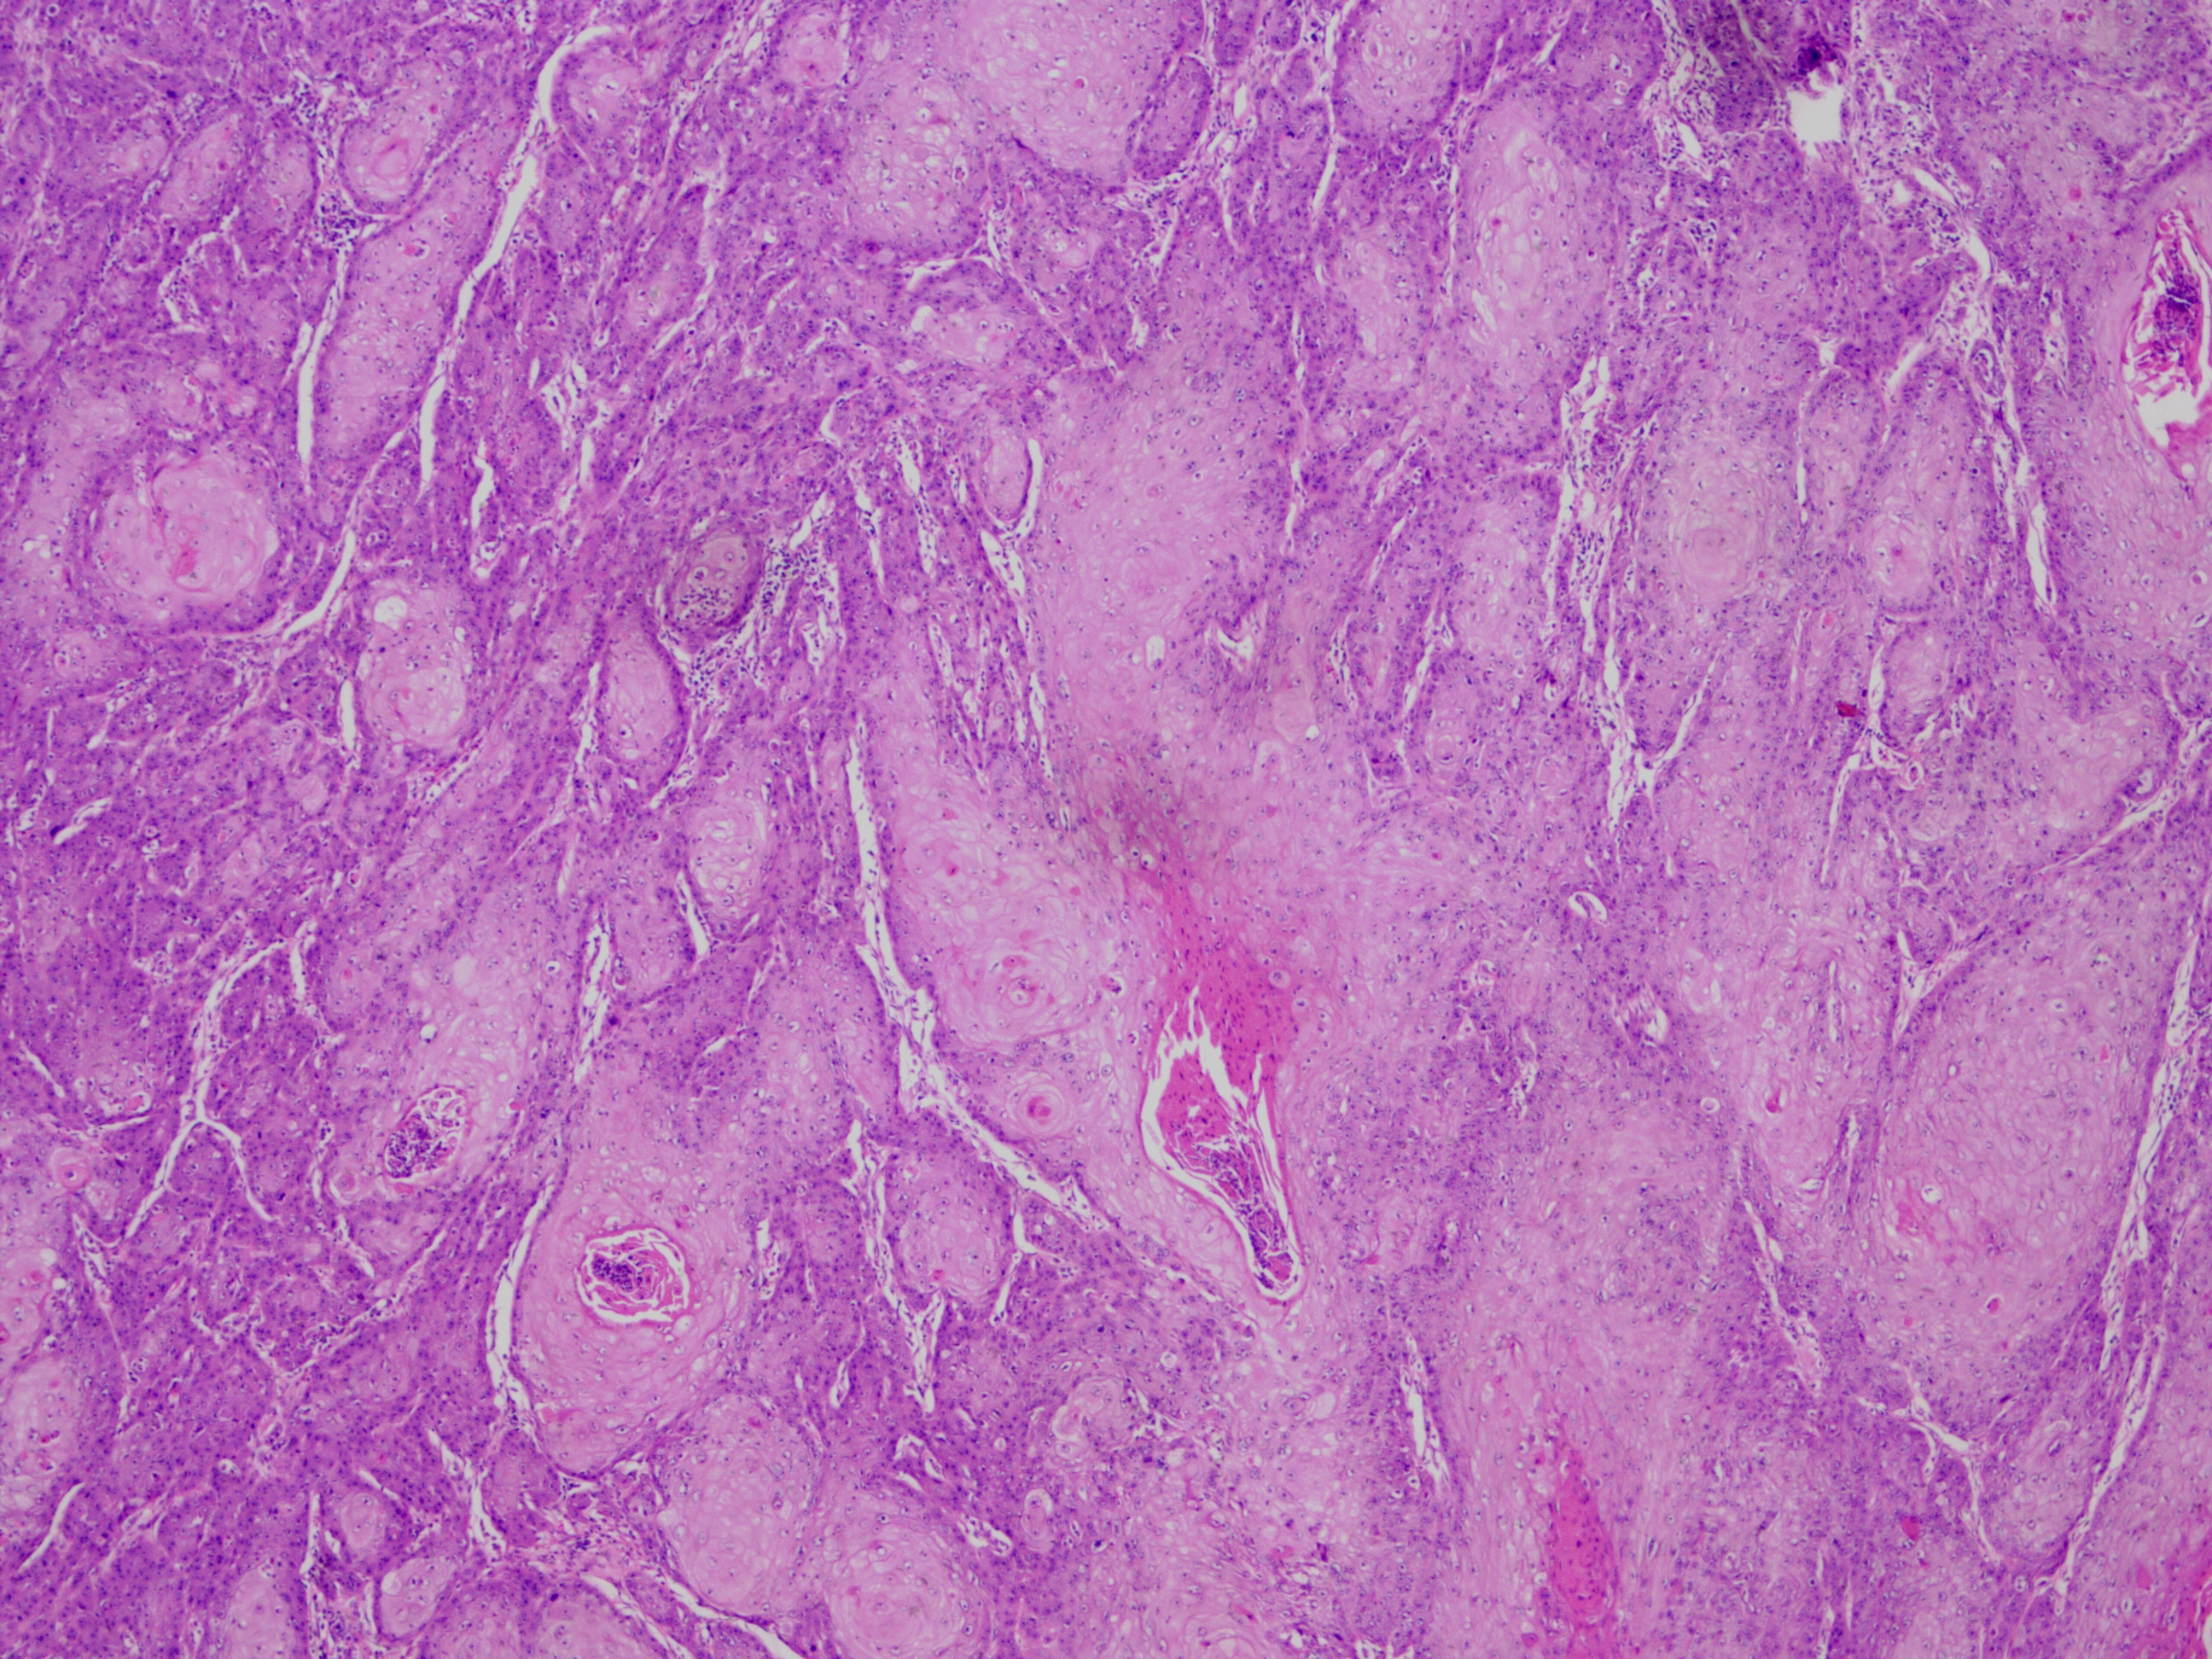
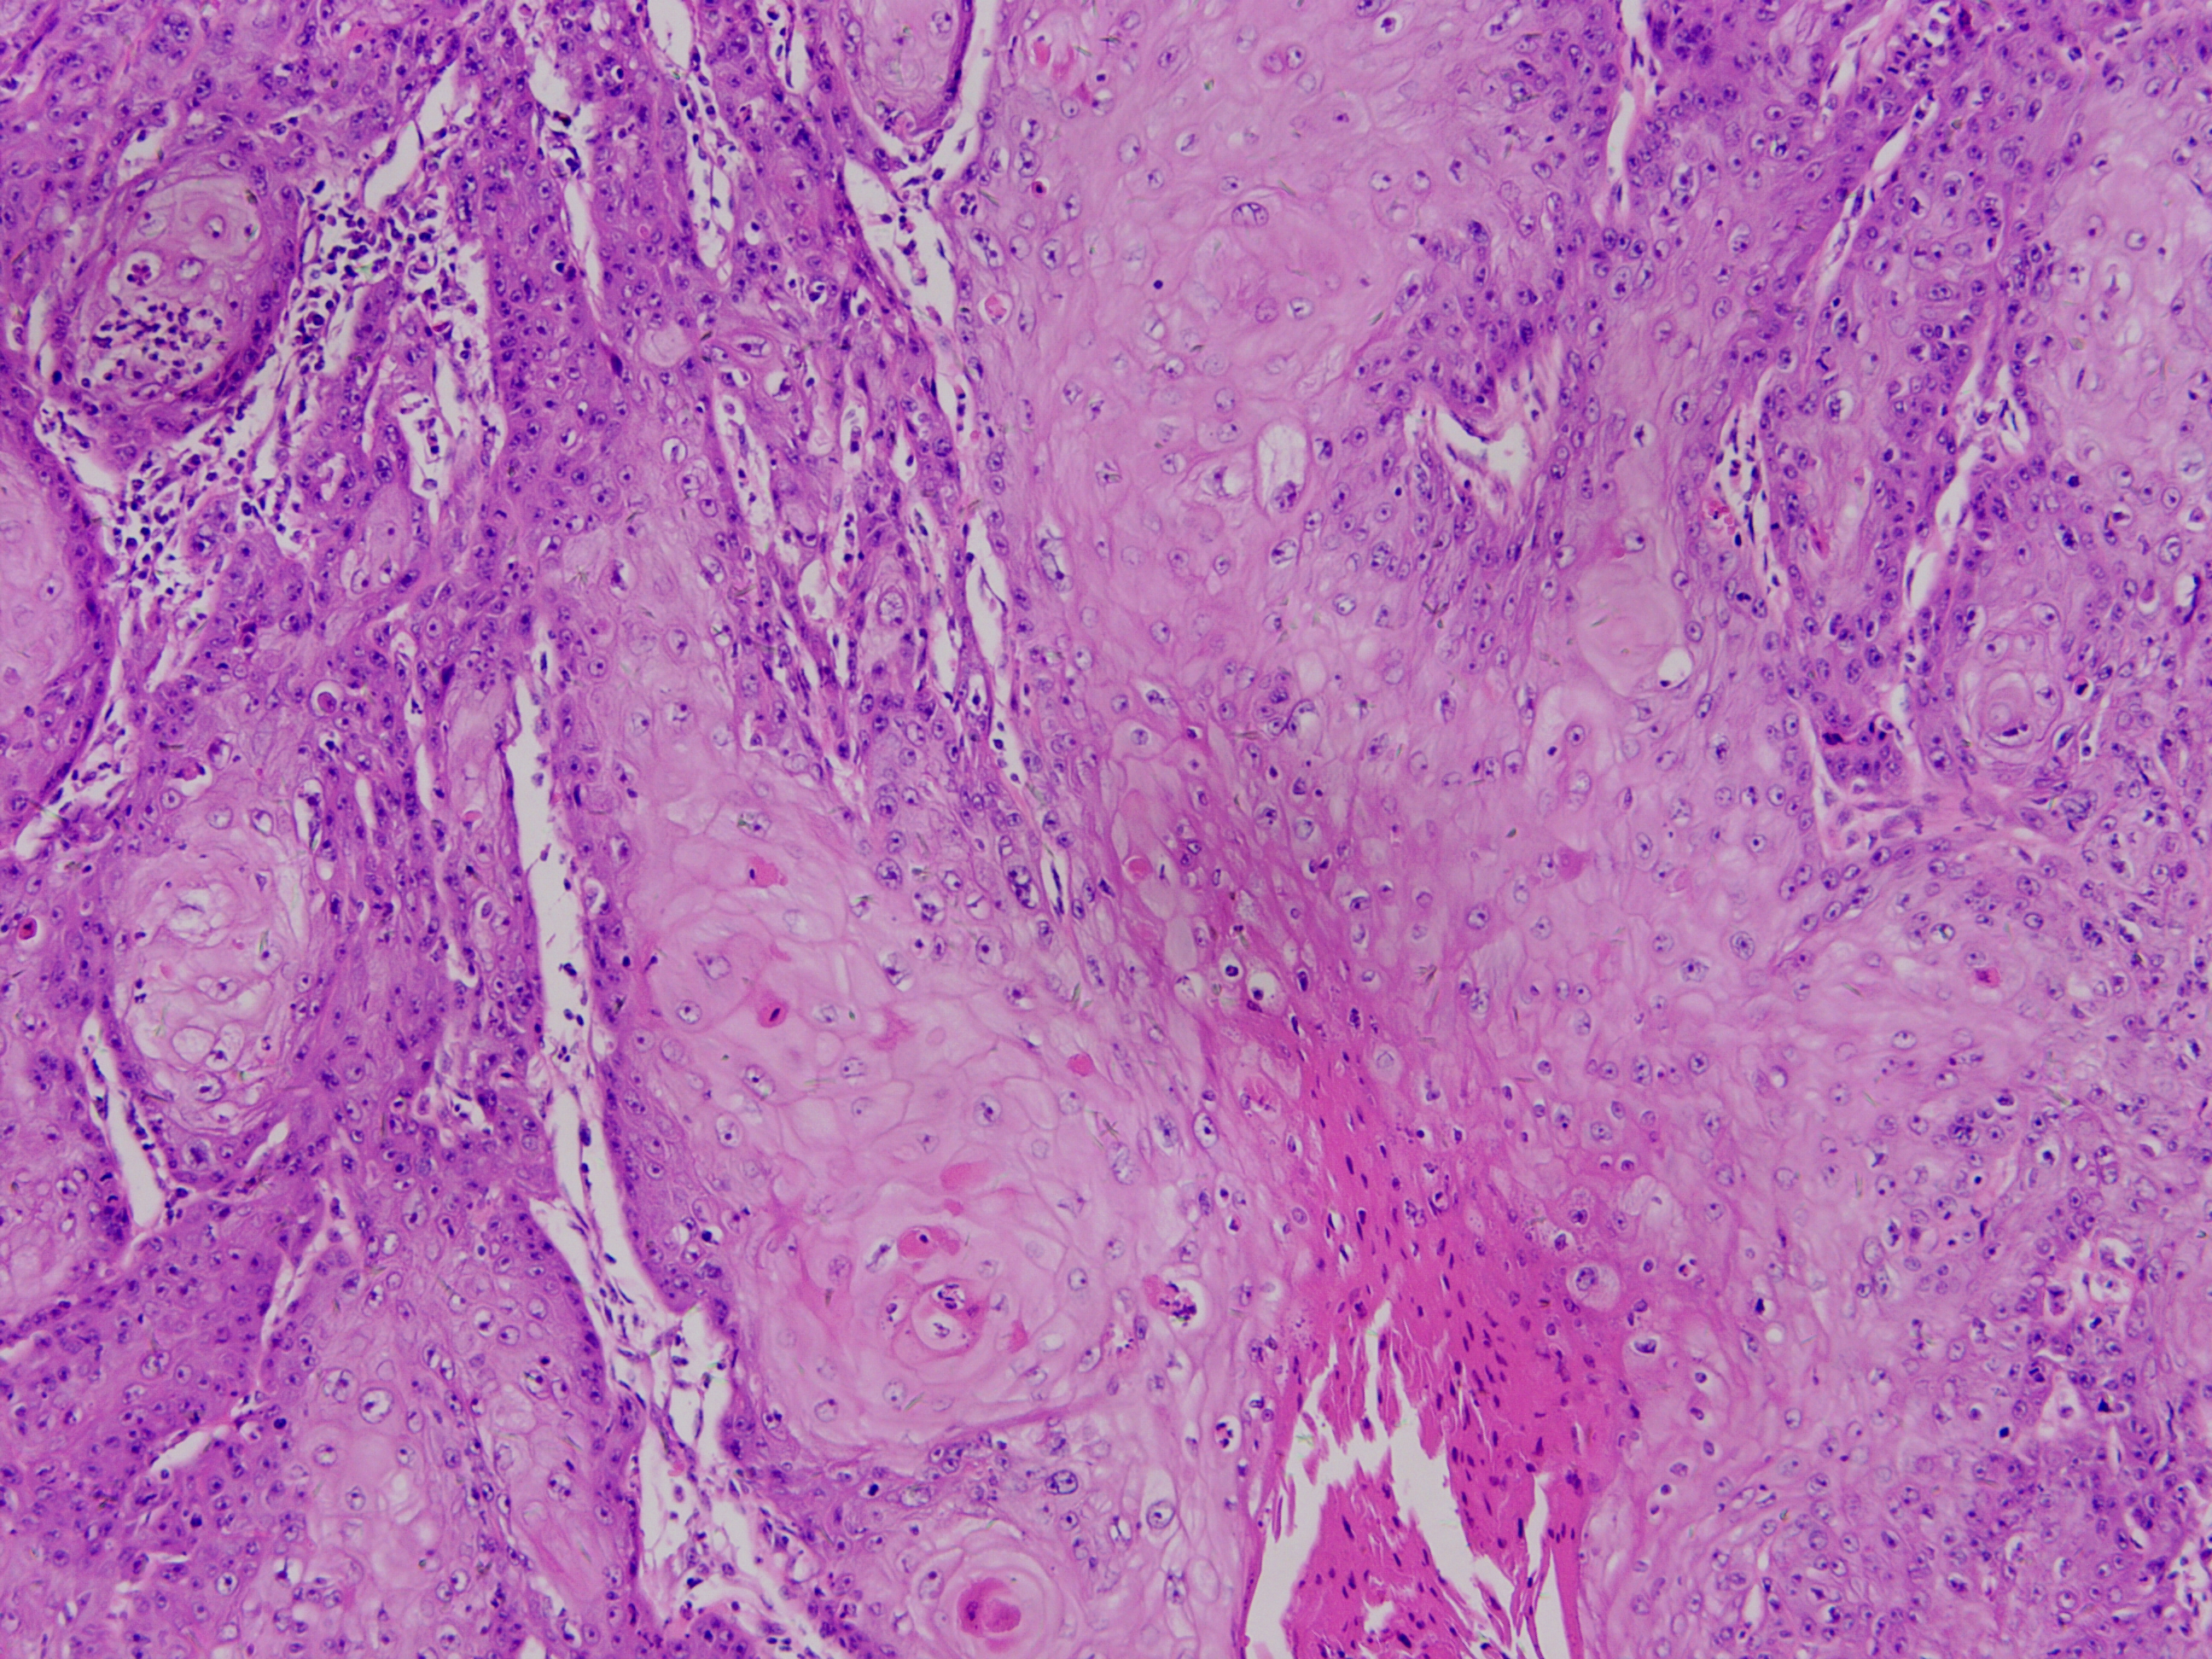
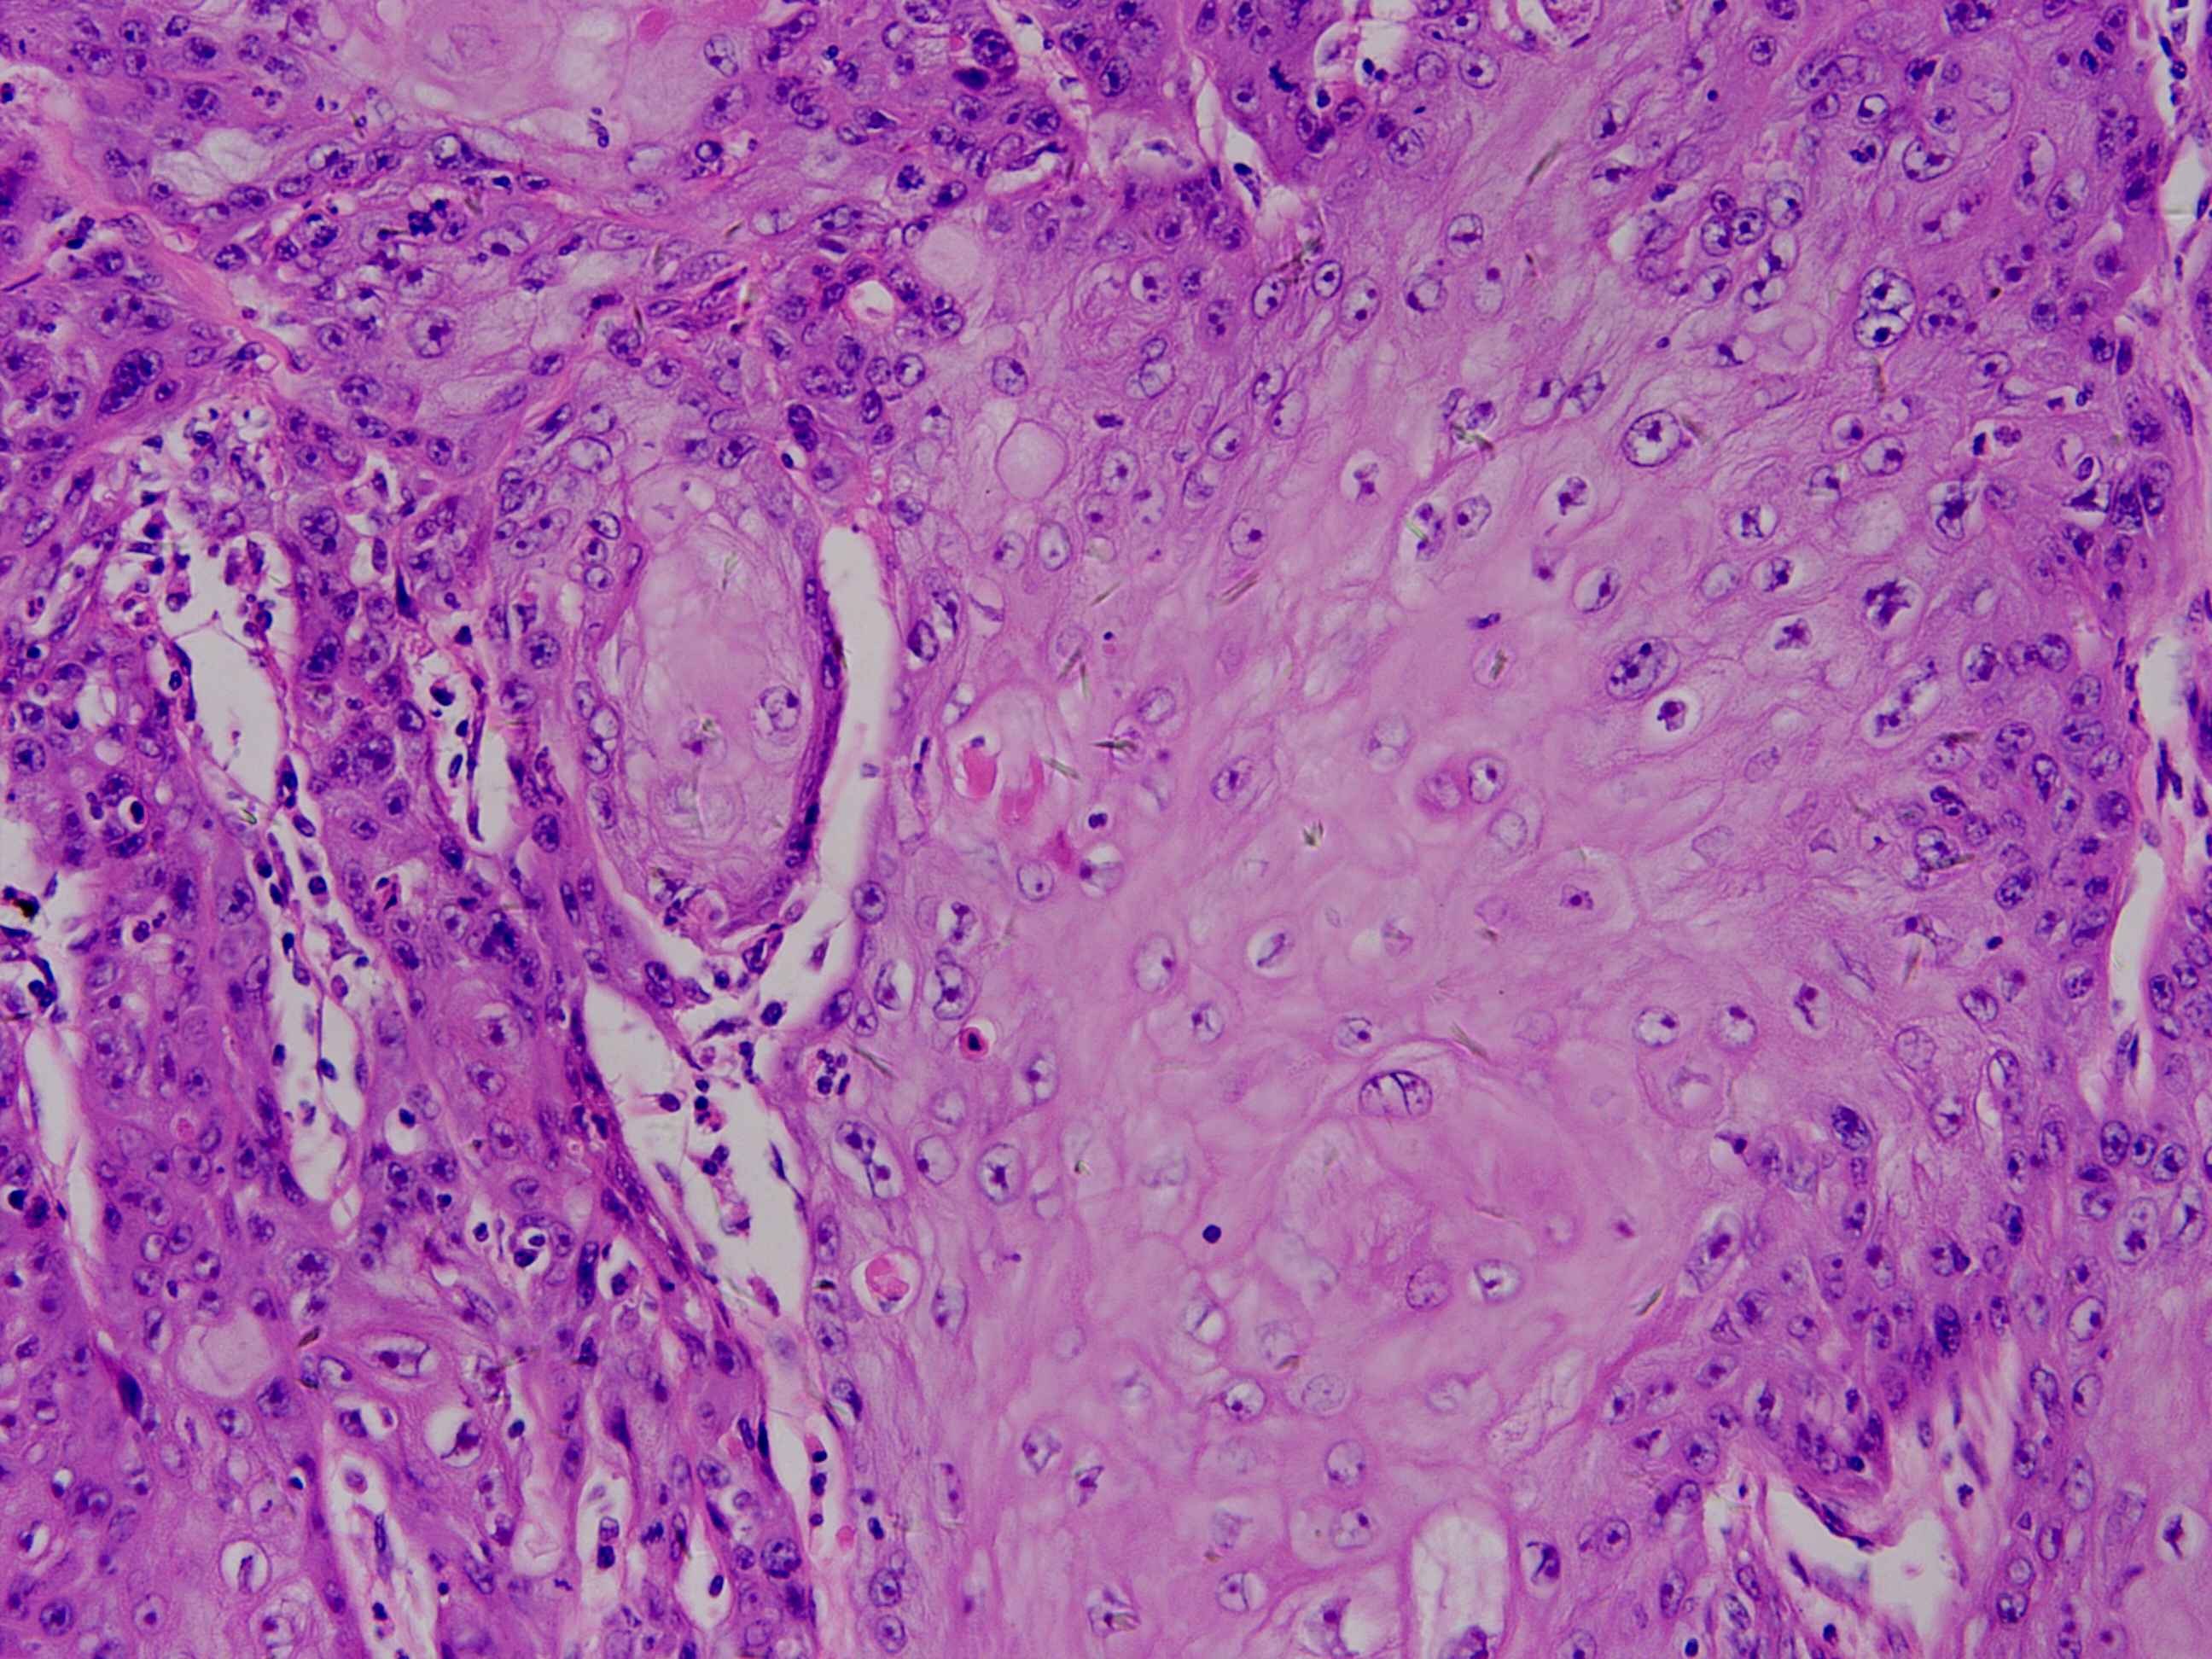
Histology of a lesion of the gingiva or jaw (H&E). The pathologist photographed the tumor core at original magnifications of x40, x100 and x200, in that order.
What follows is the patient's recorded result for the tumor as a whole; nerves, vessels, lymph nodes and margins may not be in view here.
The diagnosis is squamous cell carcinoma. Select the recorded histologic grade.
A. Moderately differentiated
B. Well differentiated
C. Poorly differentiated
Answer: B. Well differentiated.
The record also documents regional lymph node metastasis. The record does not list vascular invasion or perineural invasion. The resection margin was clear of tumor.